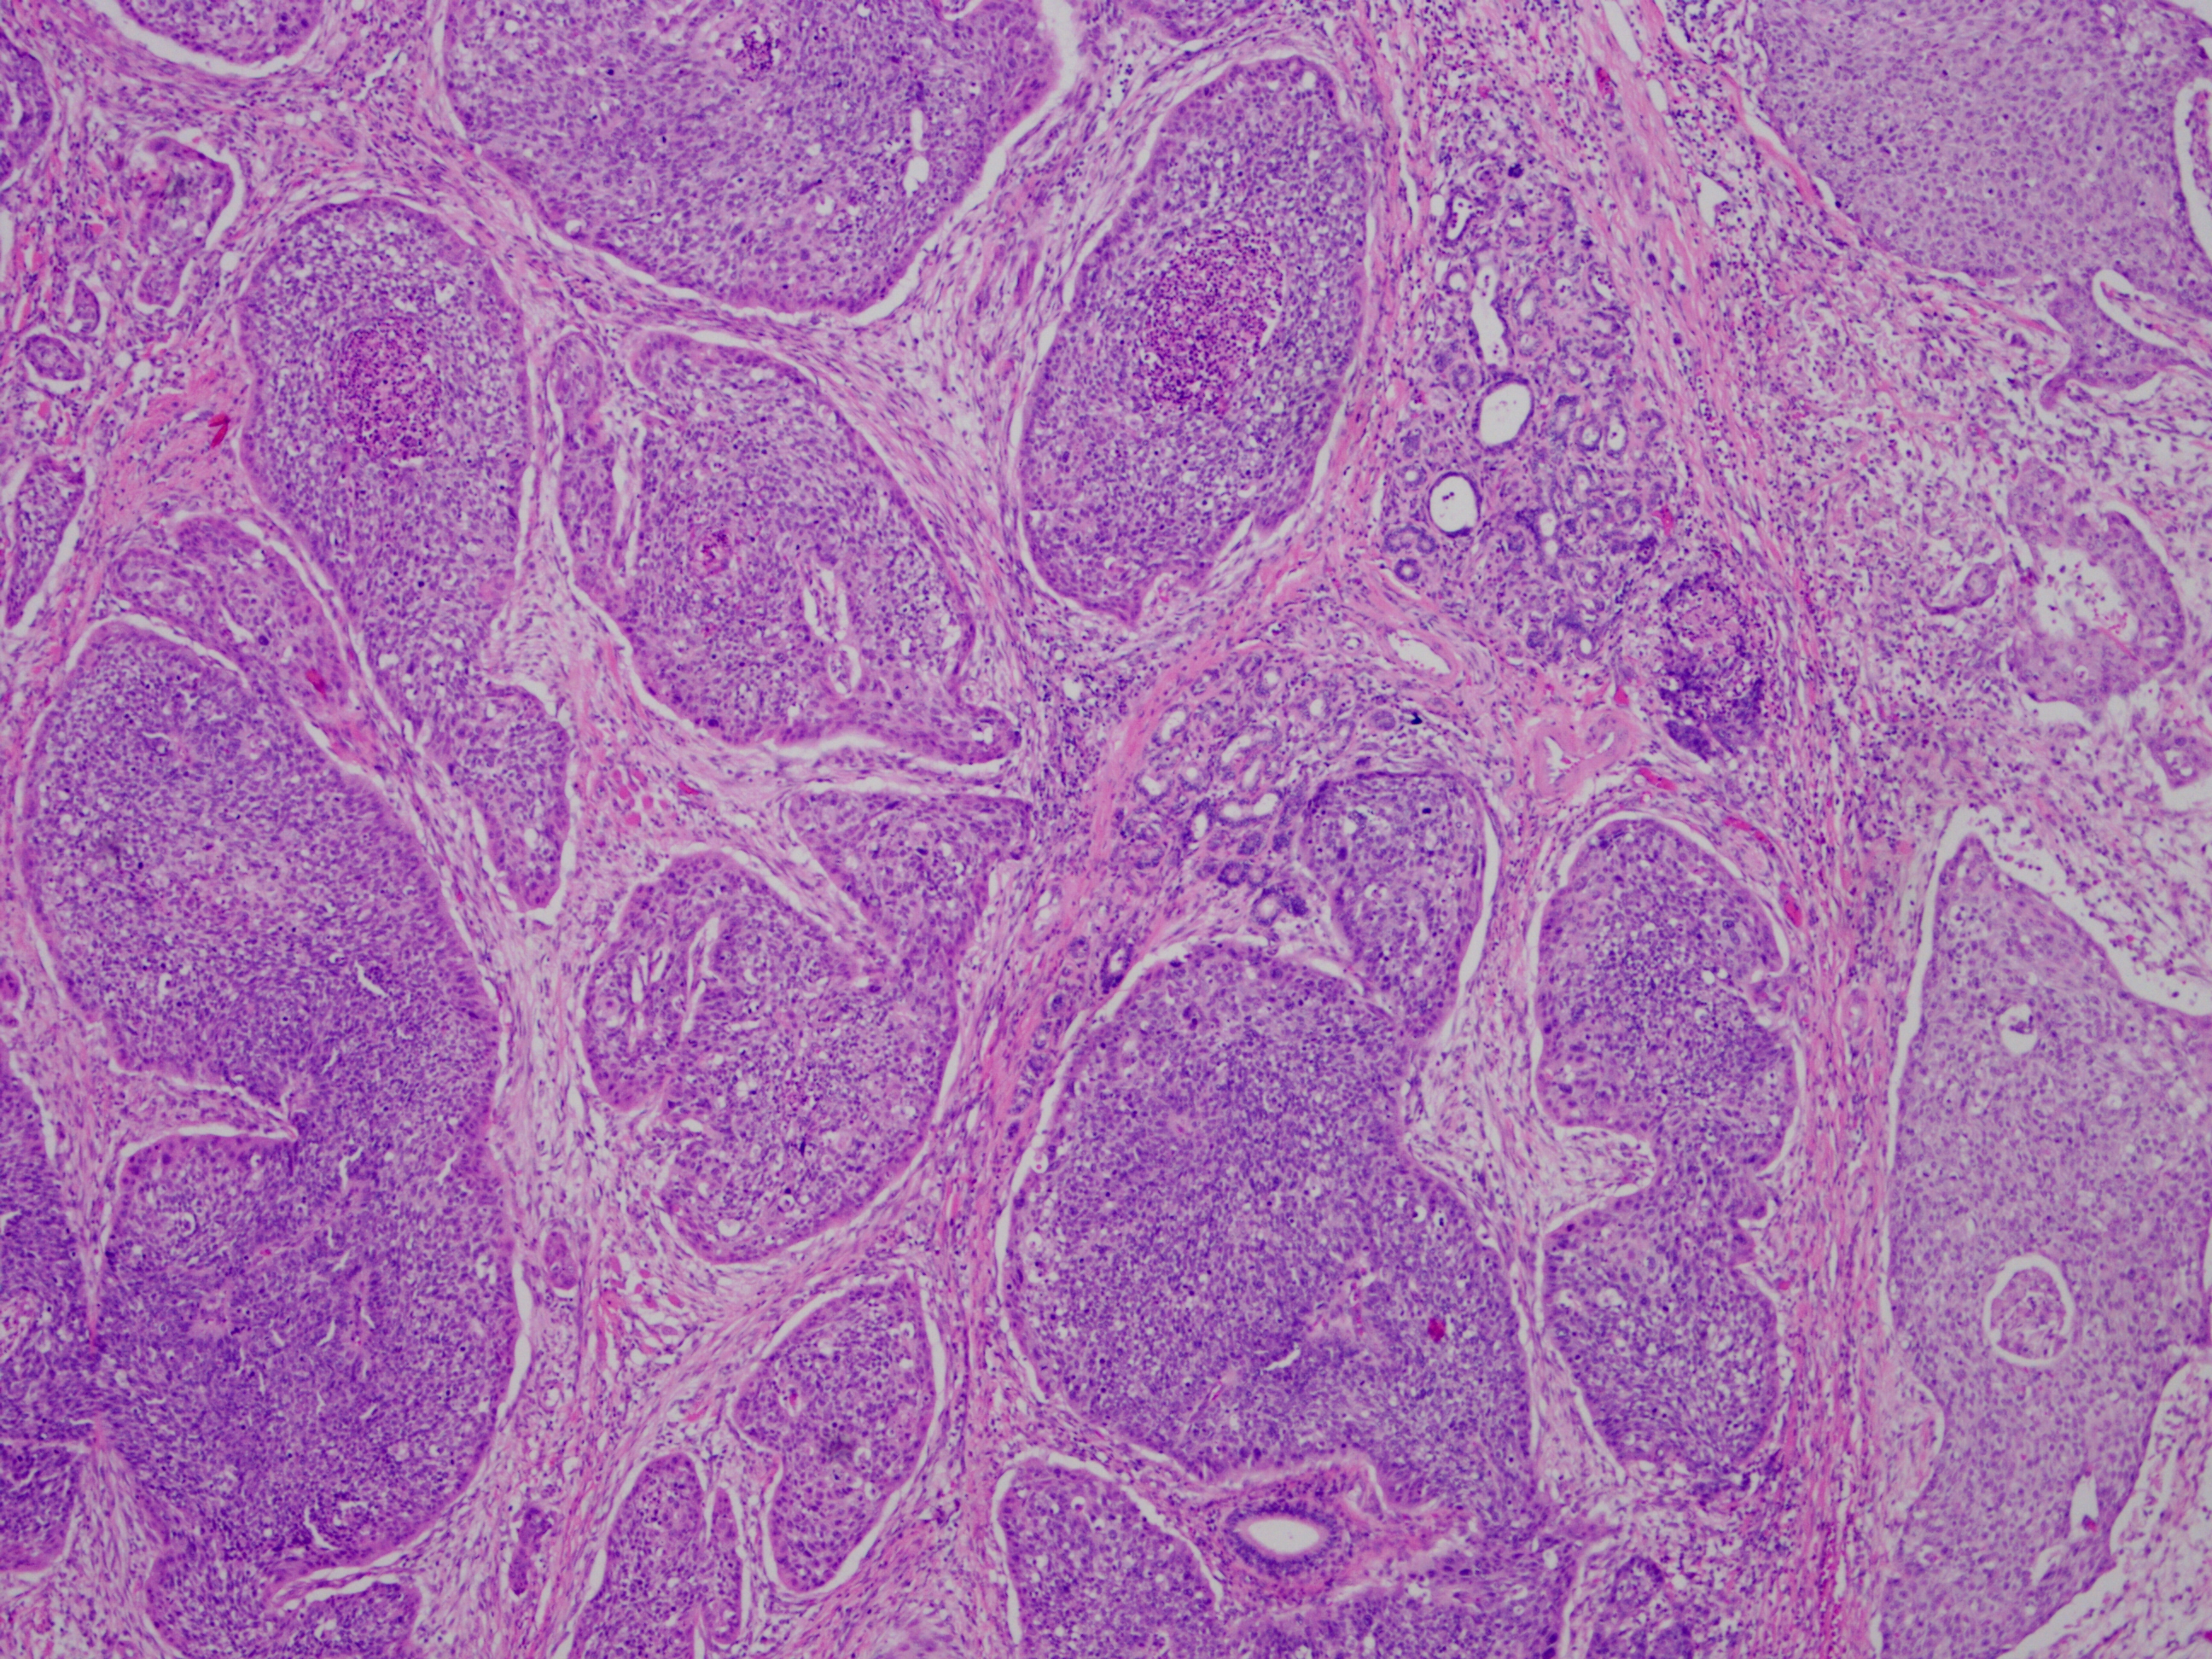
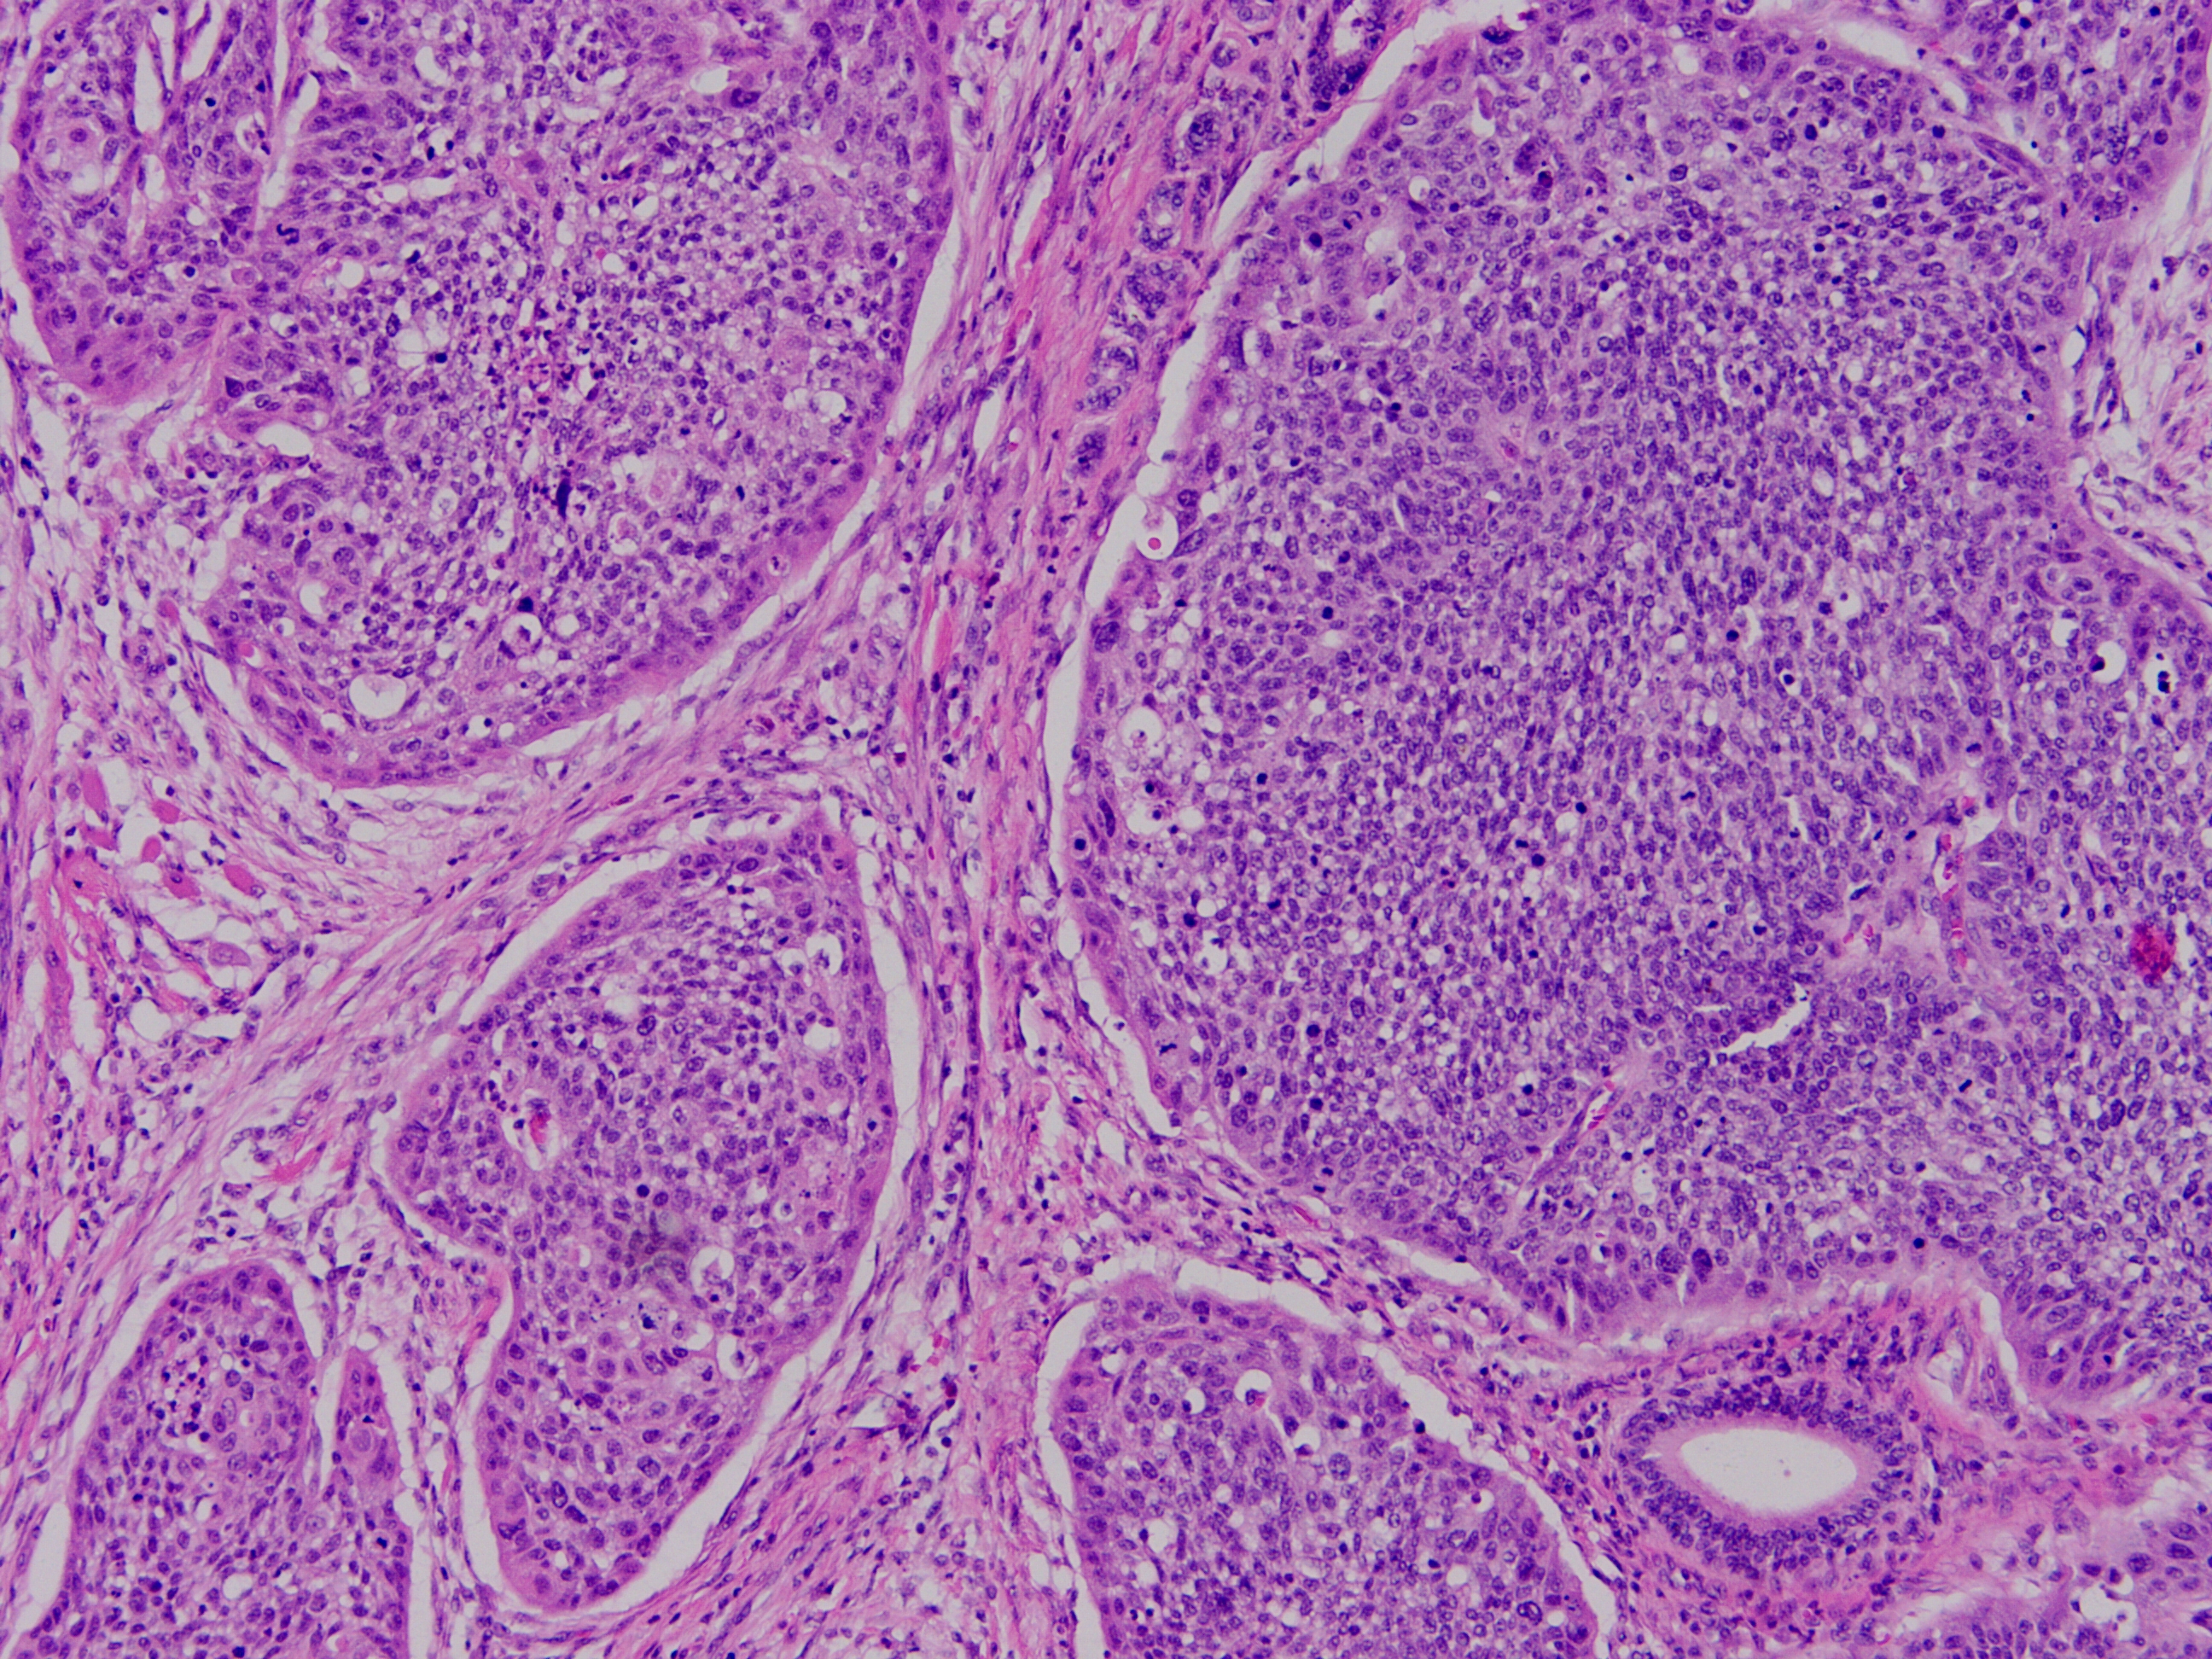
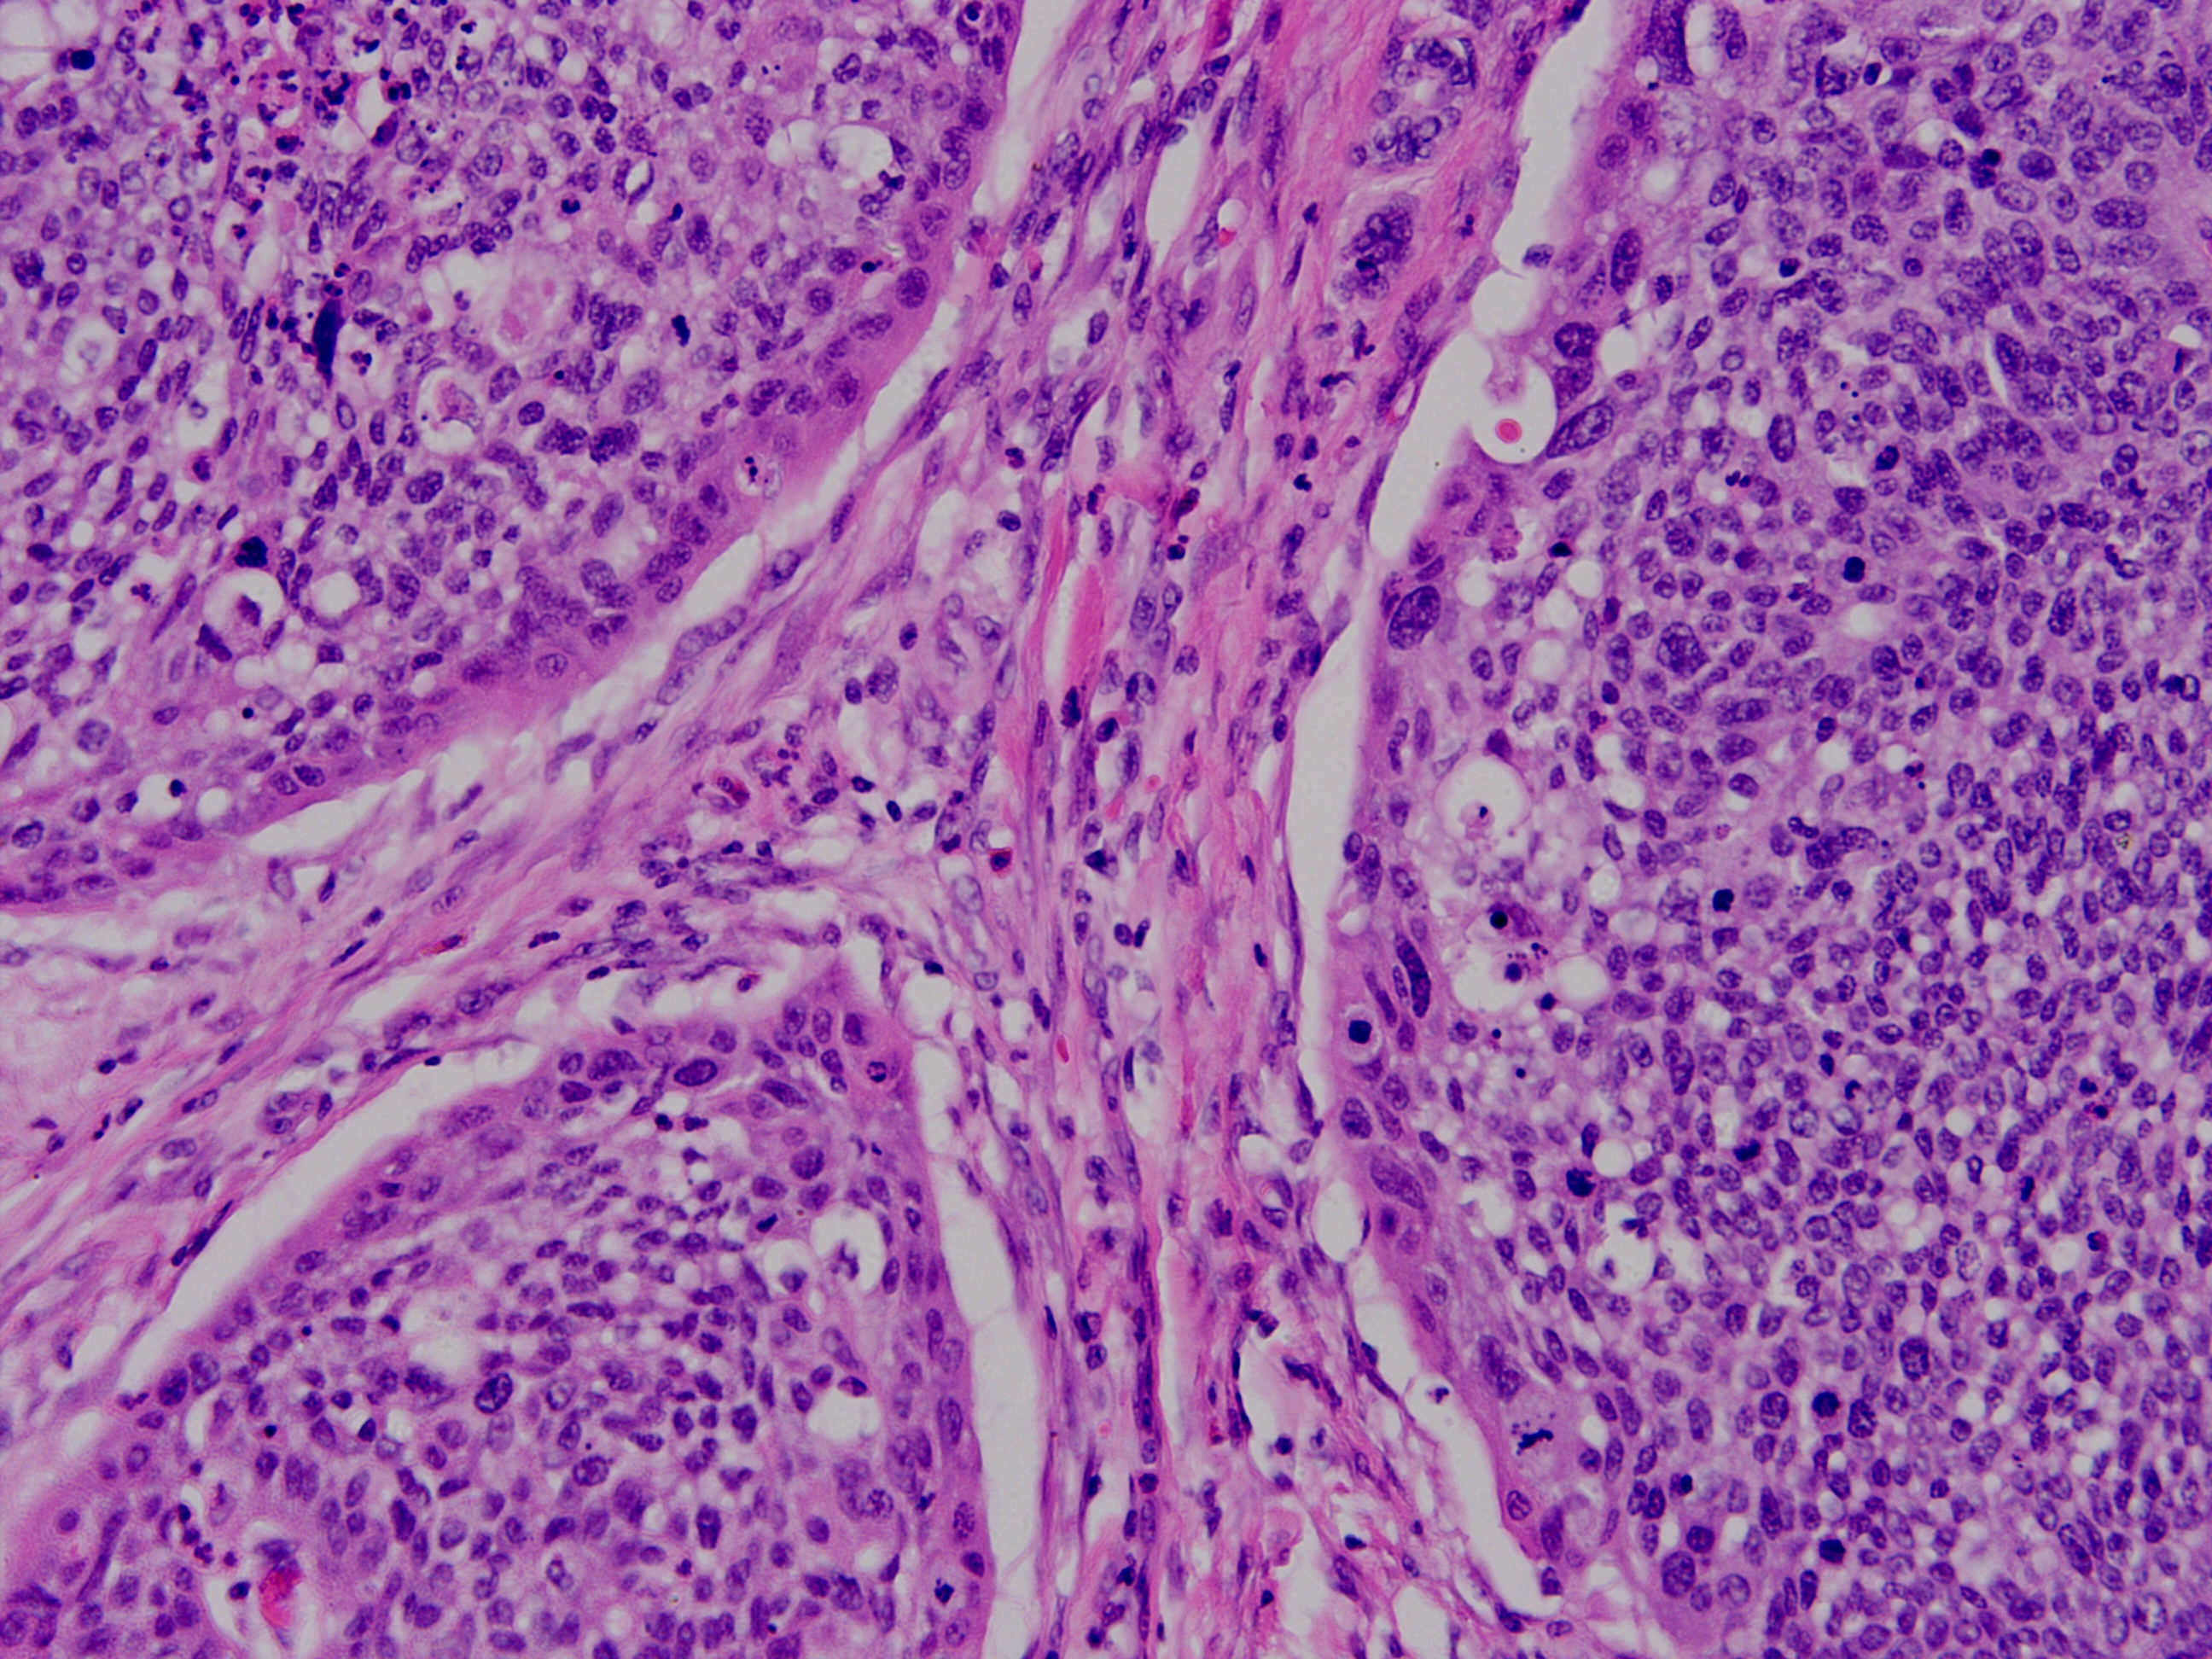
Paraffin section from the tongue, H&E: three microscope photos from the core of the tumor at original magnifications of x40, x100 and x200, in that order.
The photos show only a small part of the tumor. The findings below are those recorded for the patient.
The patient's tumor was reported as moderately differentiated oral squamous cell carcinoma. The record notes vascular invasion, perineural invasion and metastasis to head and neck lymph nodes. The record gives the resection margin as clear of tumor.